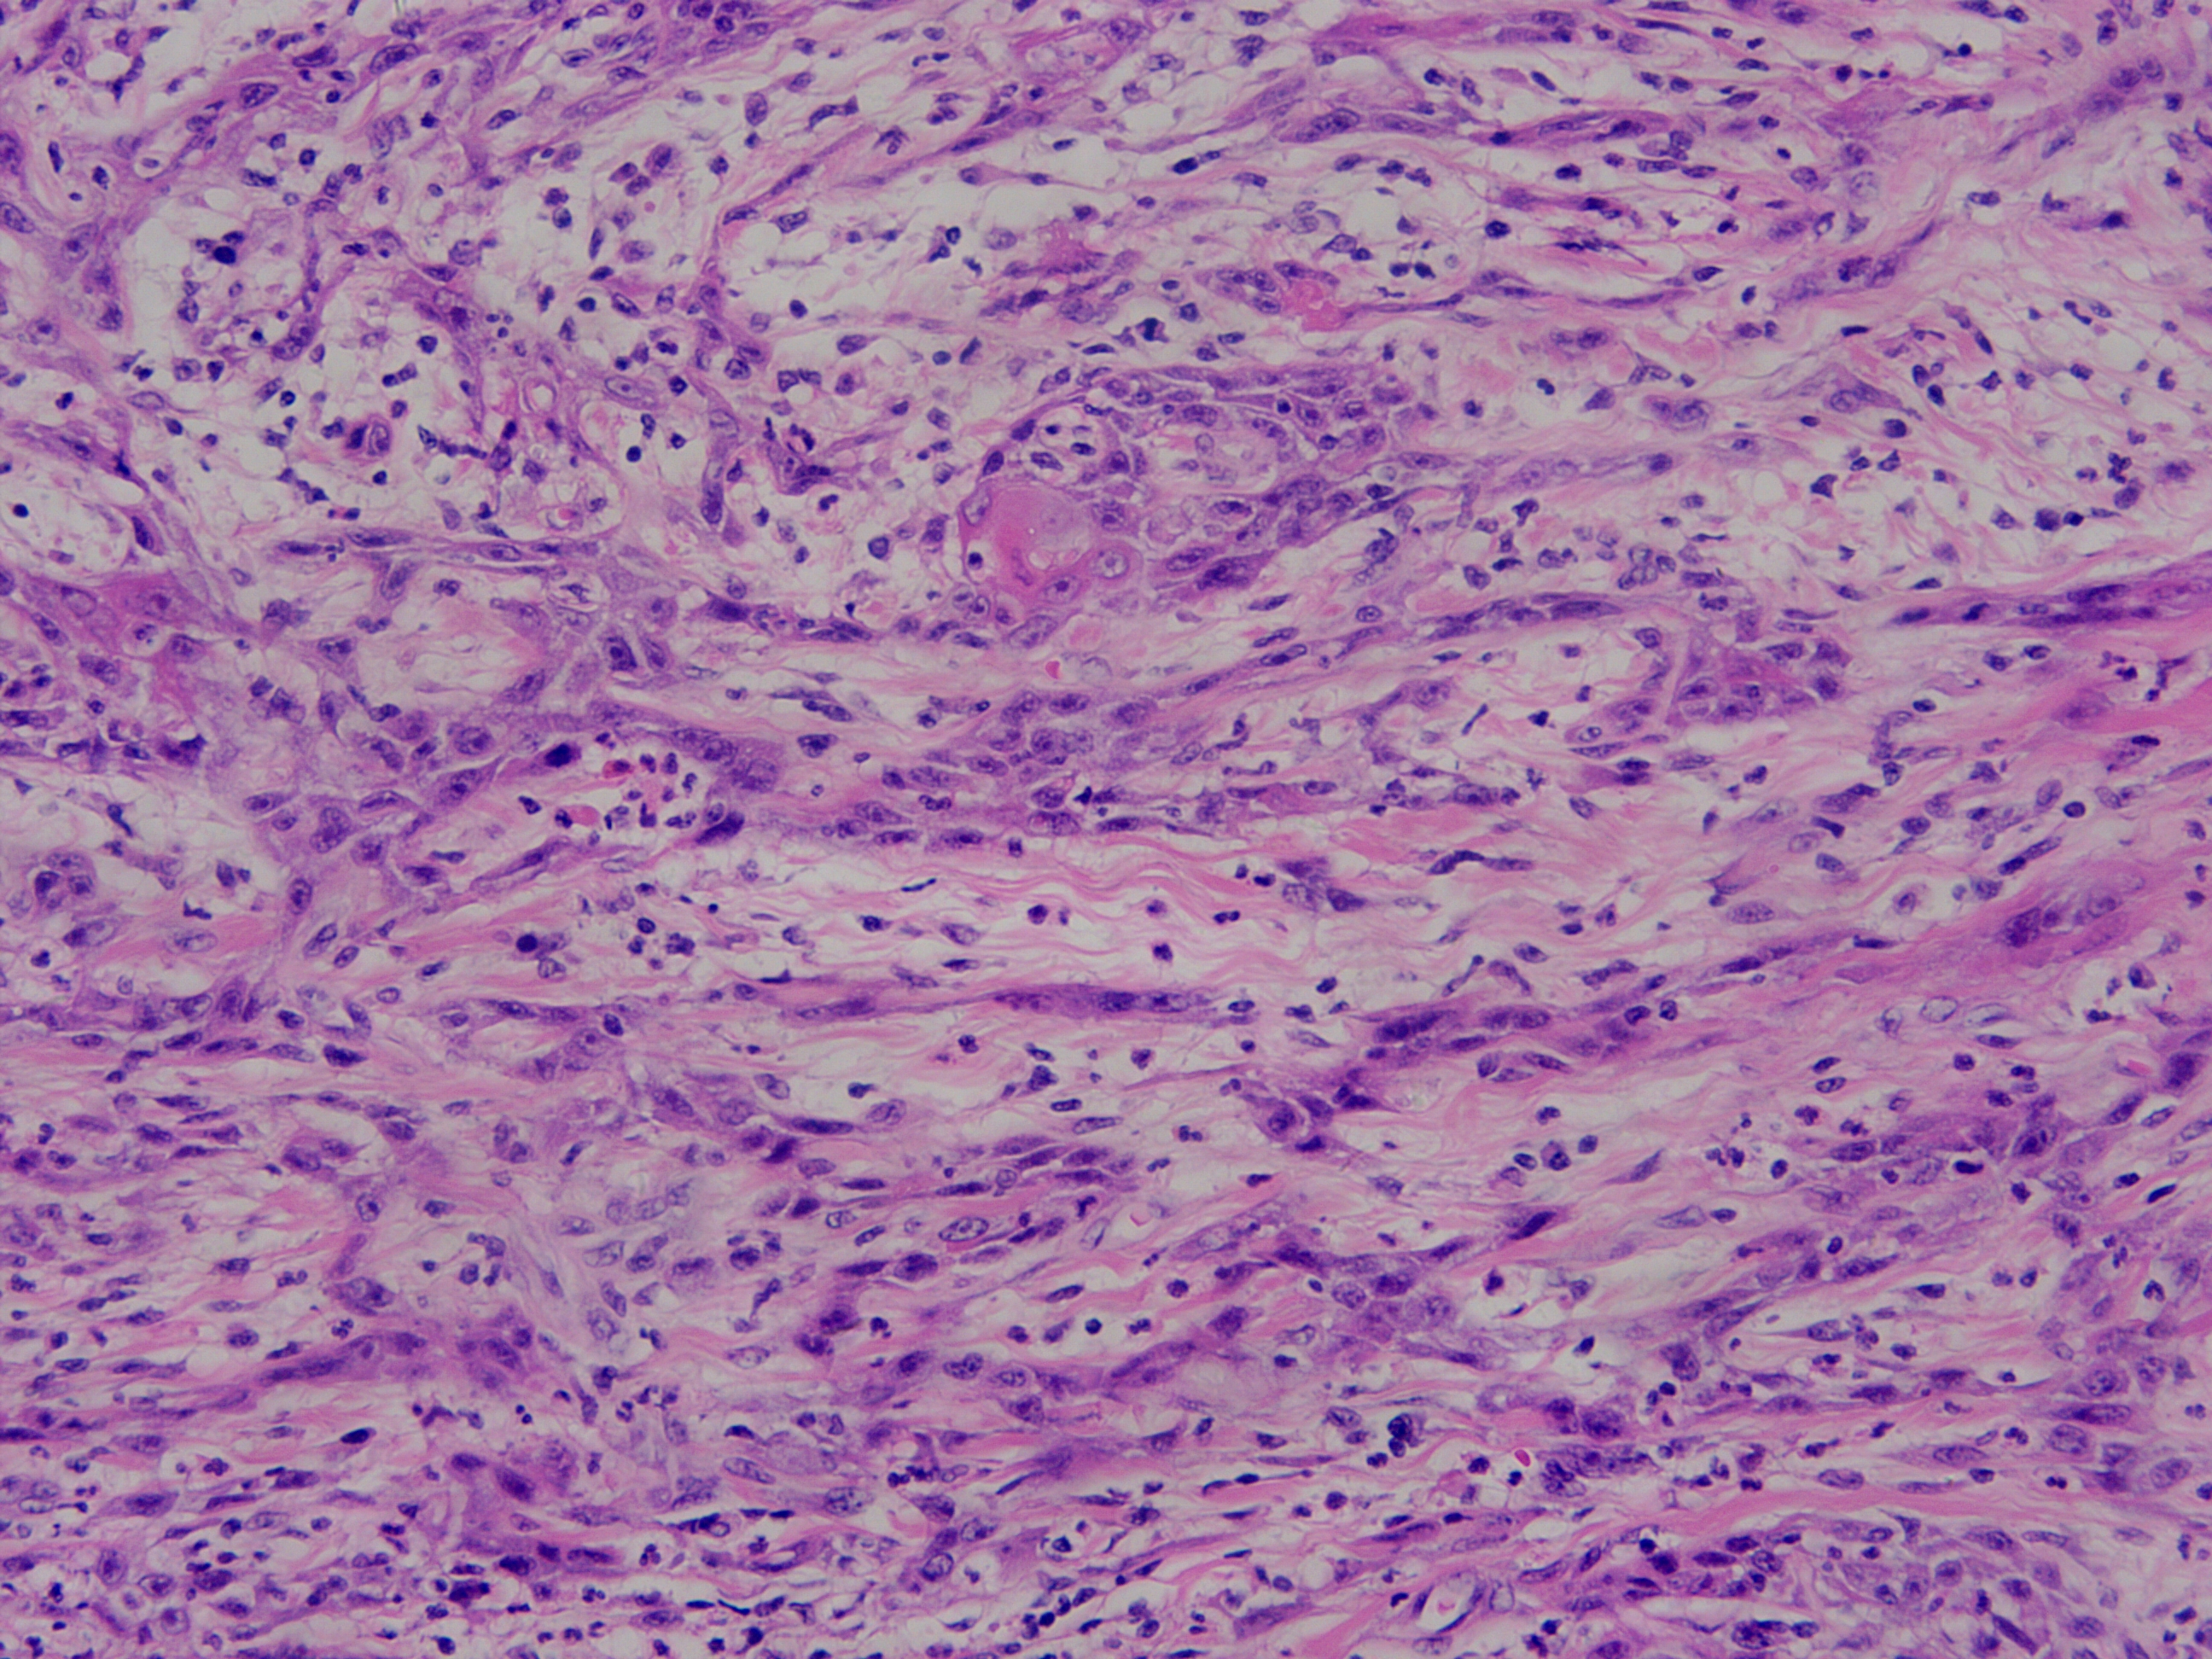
Figure 1. H&E, total magnification 200×.
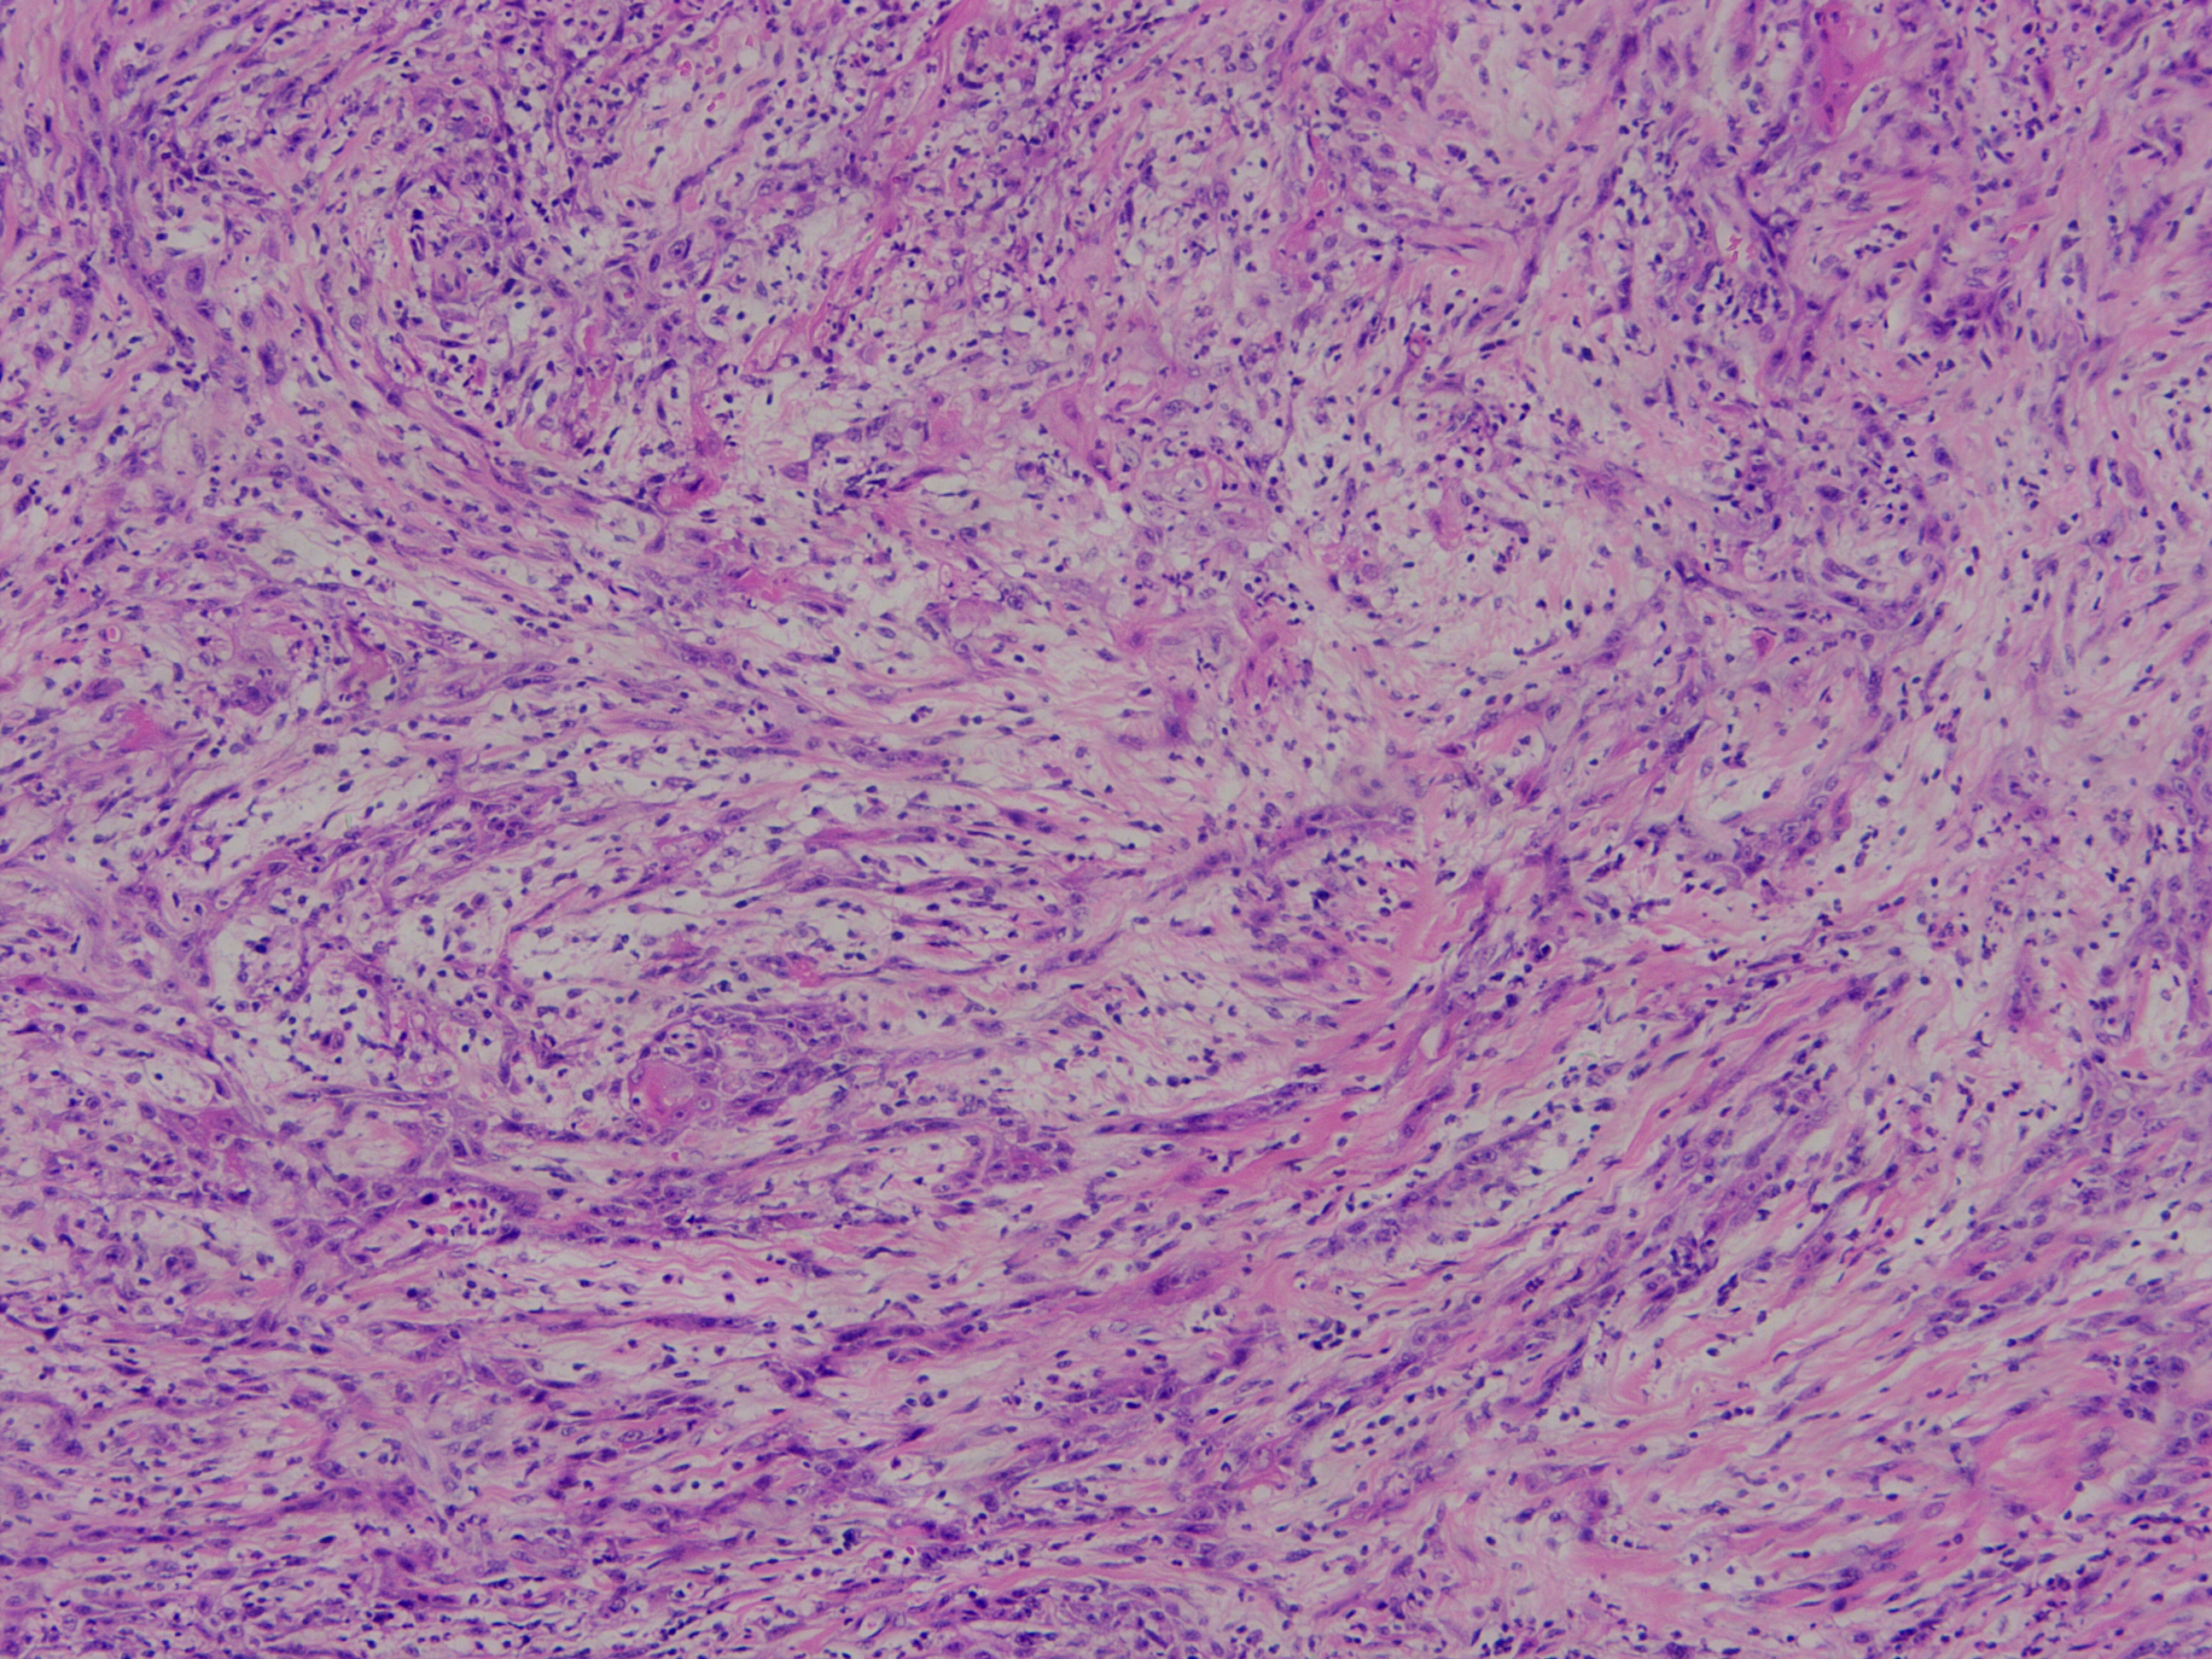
Figure 2. H&E, total magnification 100×.
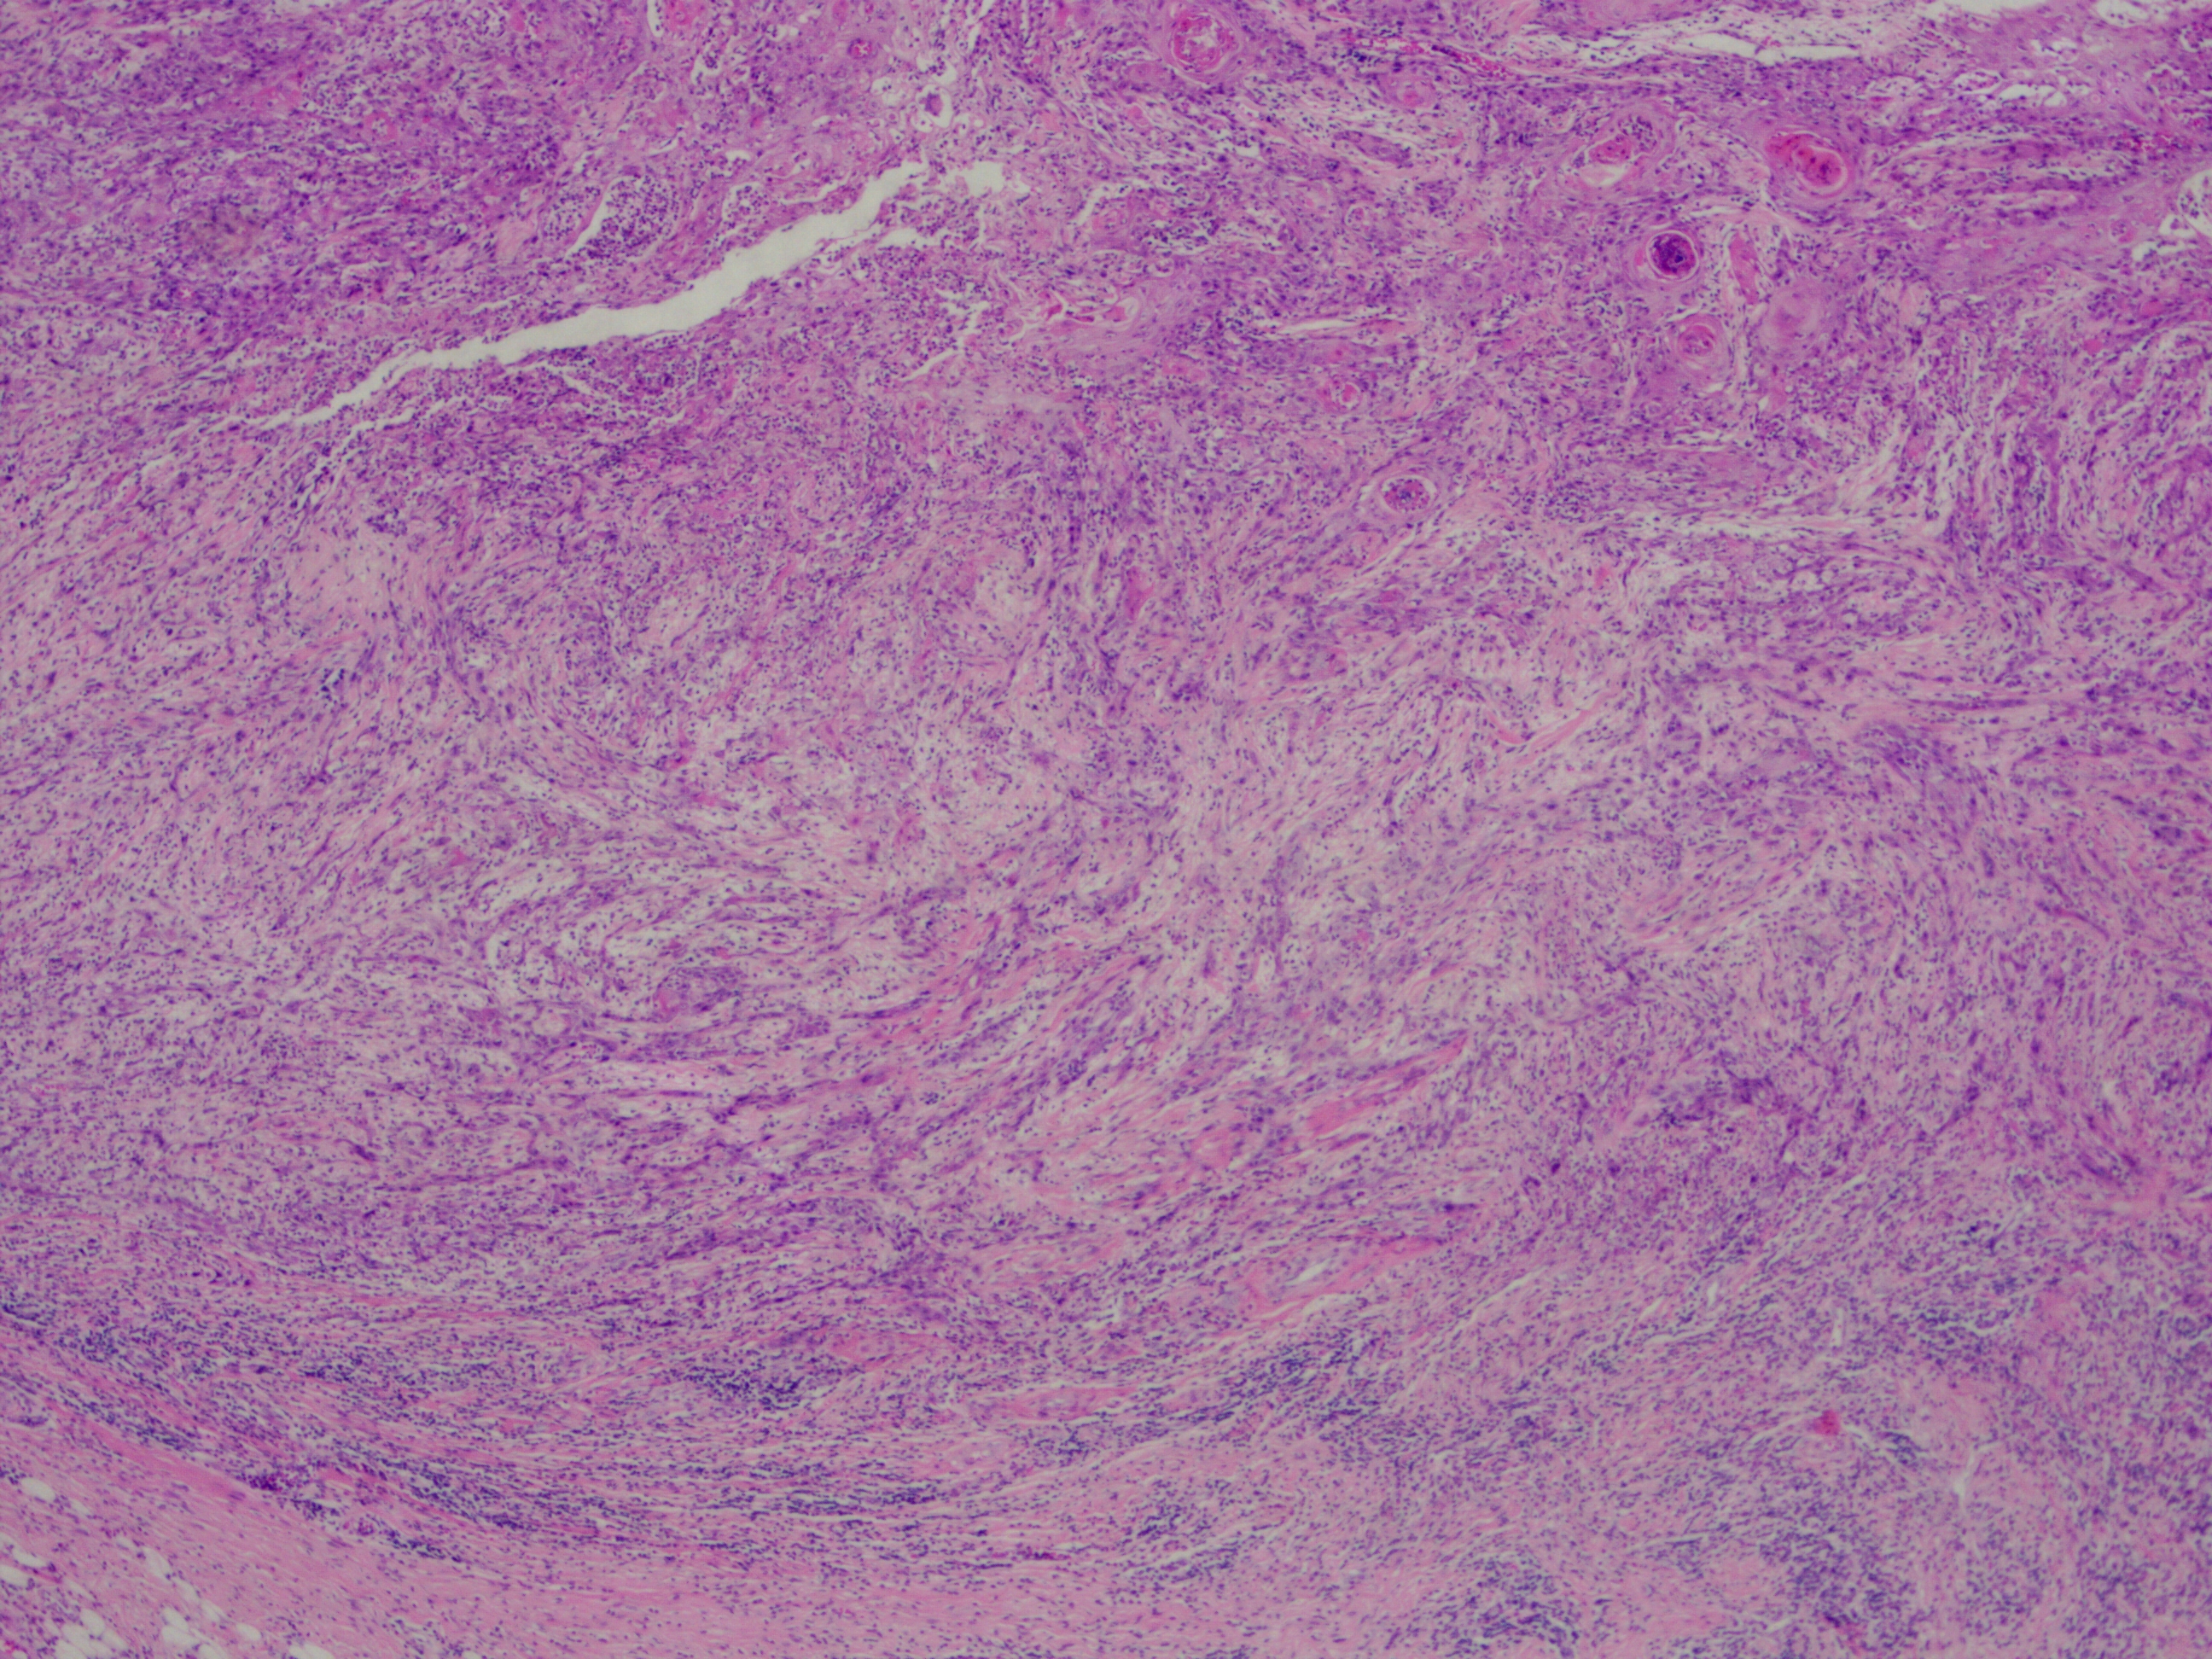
Figure 3. H&E, total magnification 40×.
Hematoxylin and eosin section from the gingiva or jaw, with the center of the lesion photographed through the microscope.
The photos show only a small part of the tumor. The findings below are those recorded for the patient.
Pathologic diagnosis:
Squamous cell carcinoma, poorly differentiated.
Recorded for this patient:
The record notes metastasis to head and neck lymph nodes. The record does not list vascular invasion or perineural invasion (PNI). The surgical margin was recorded as negative.